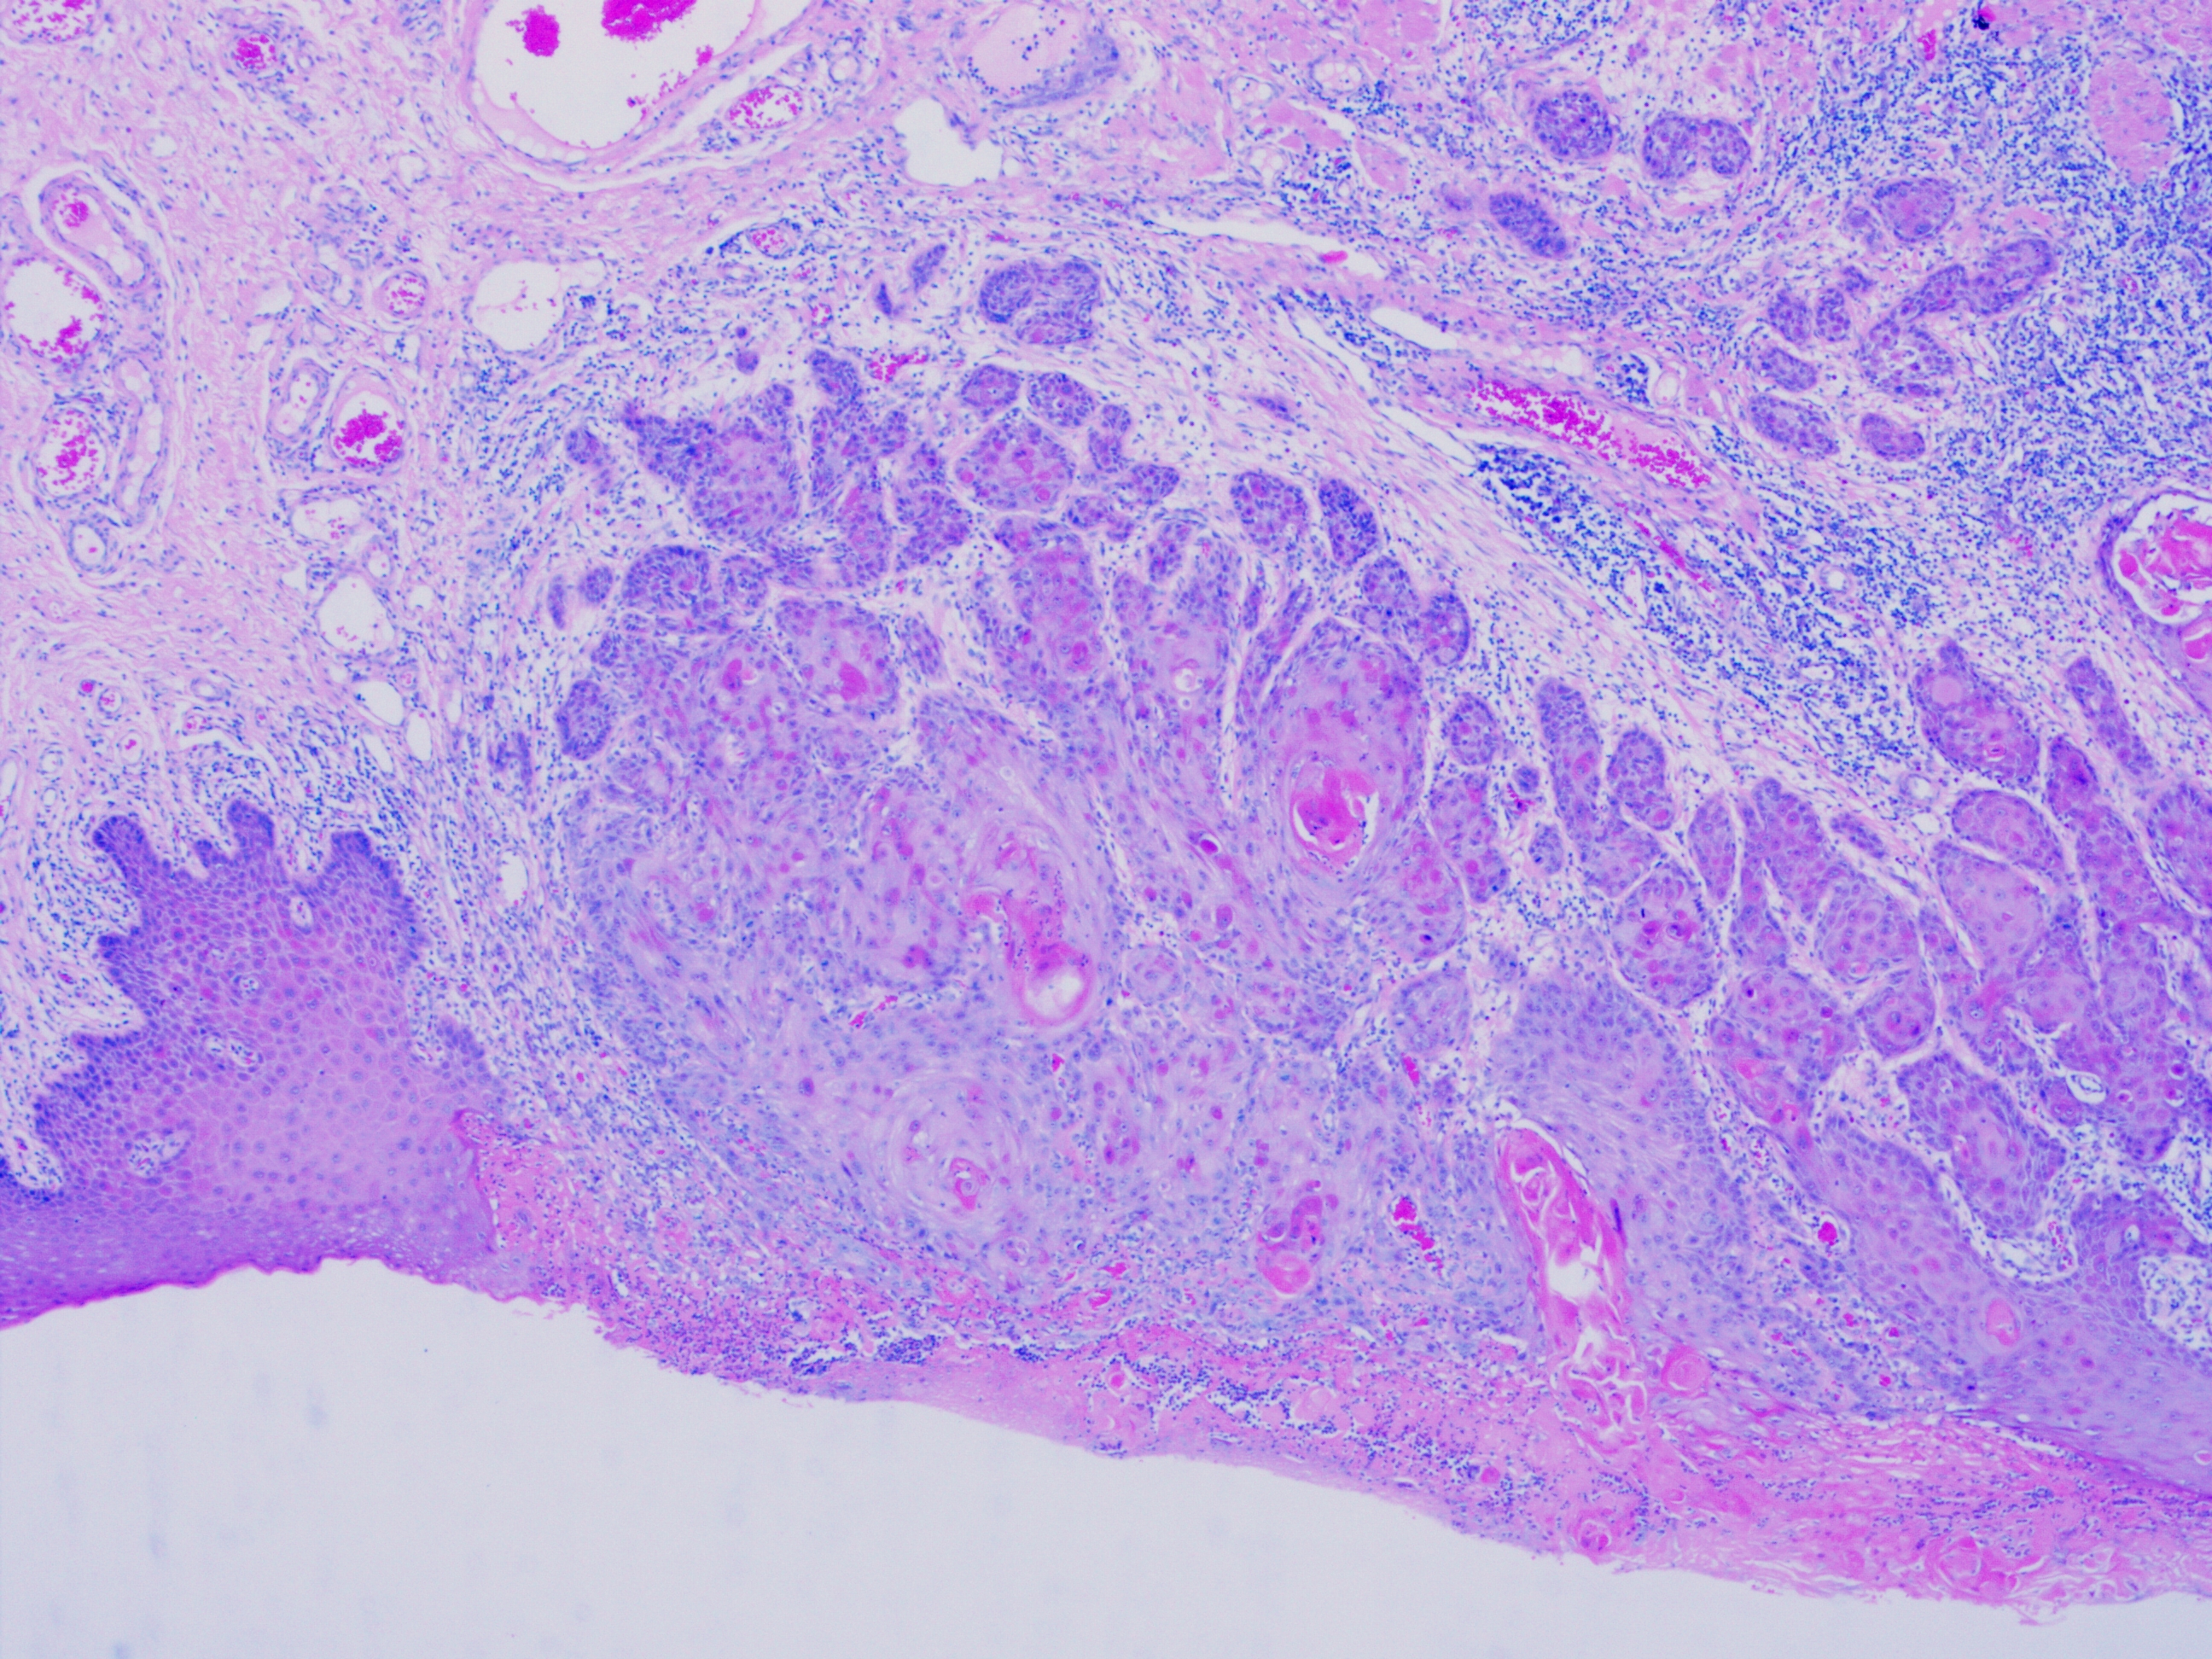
Above: 4× objective.
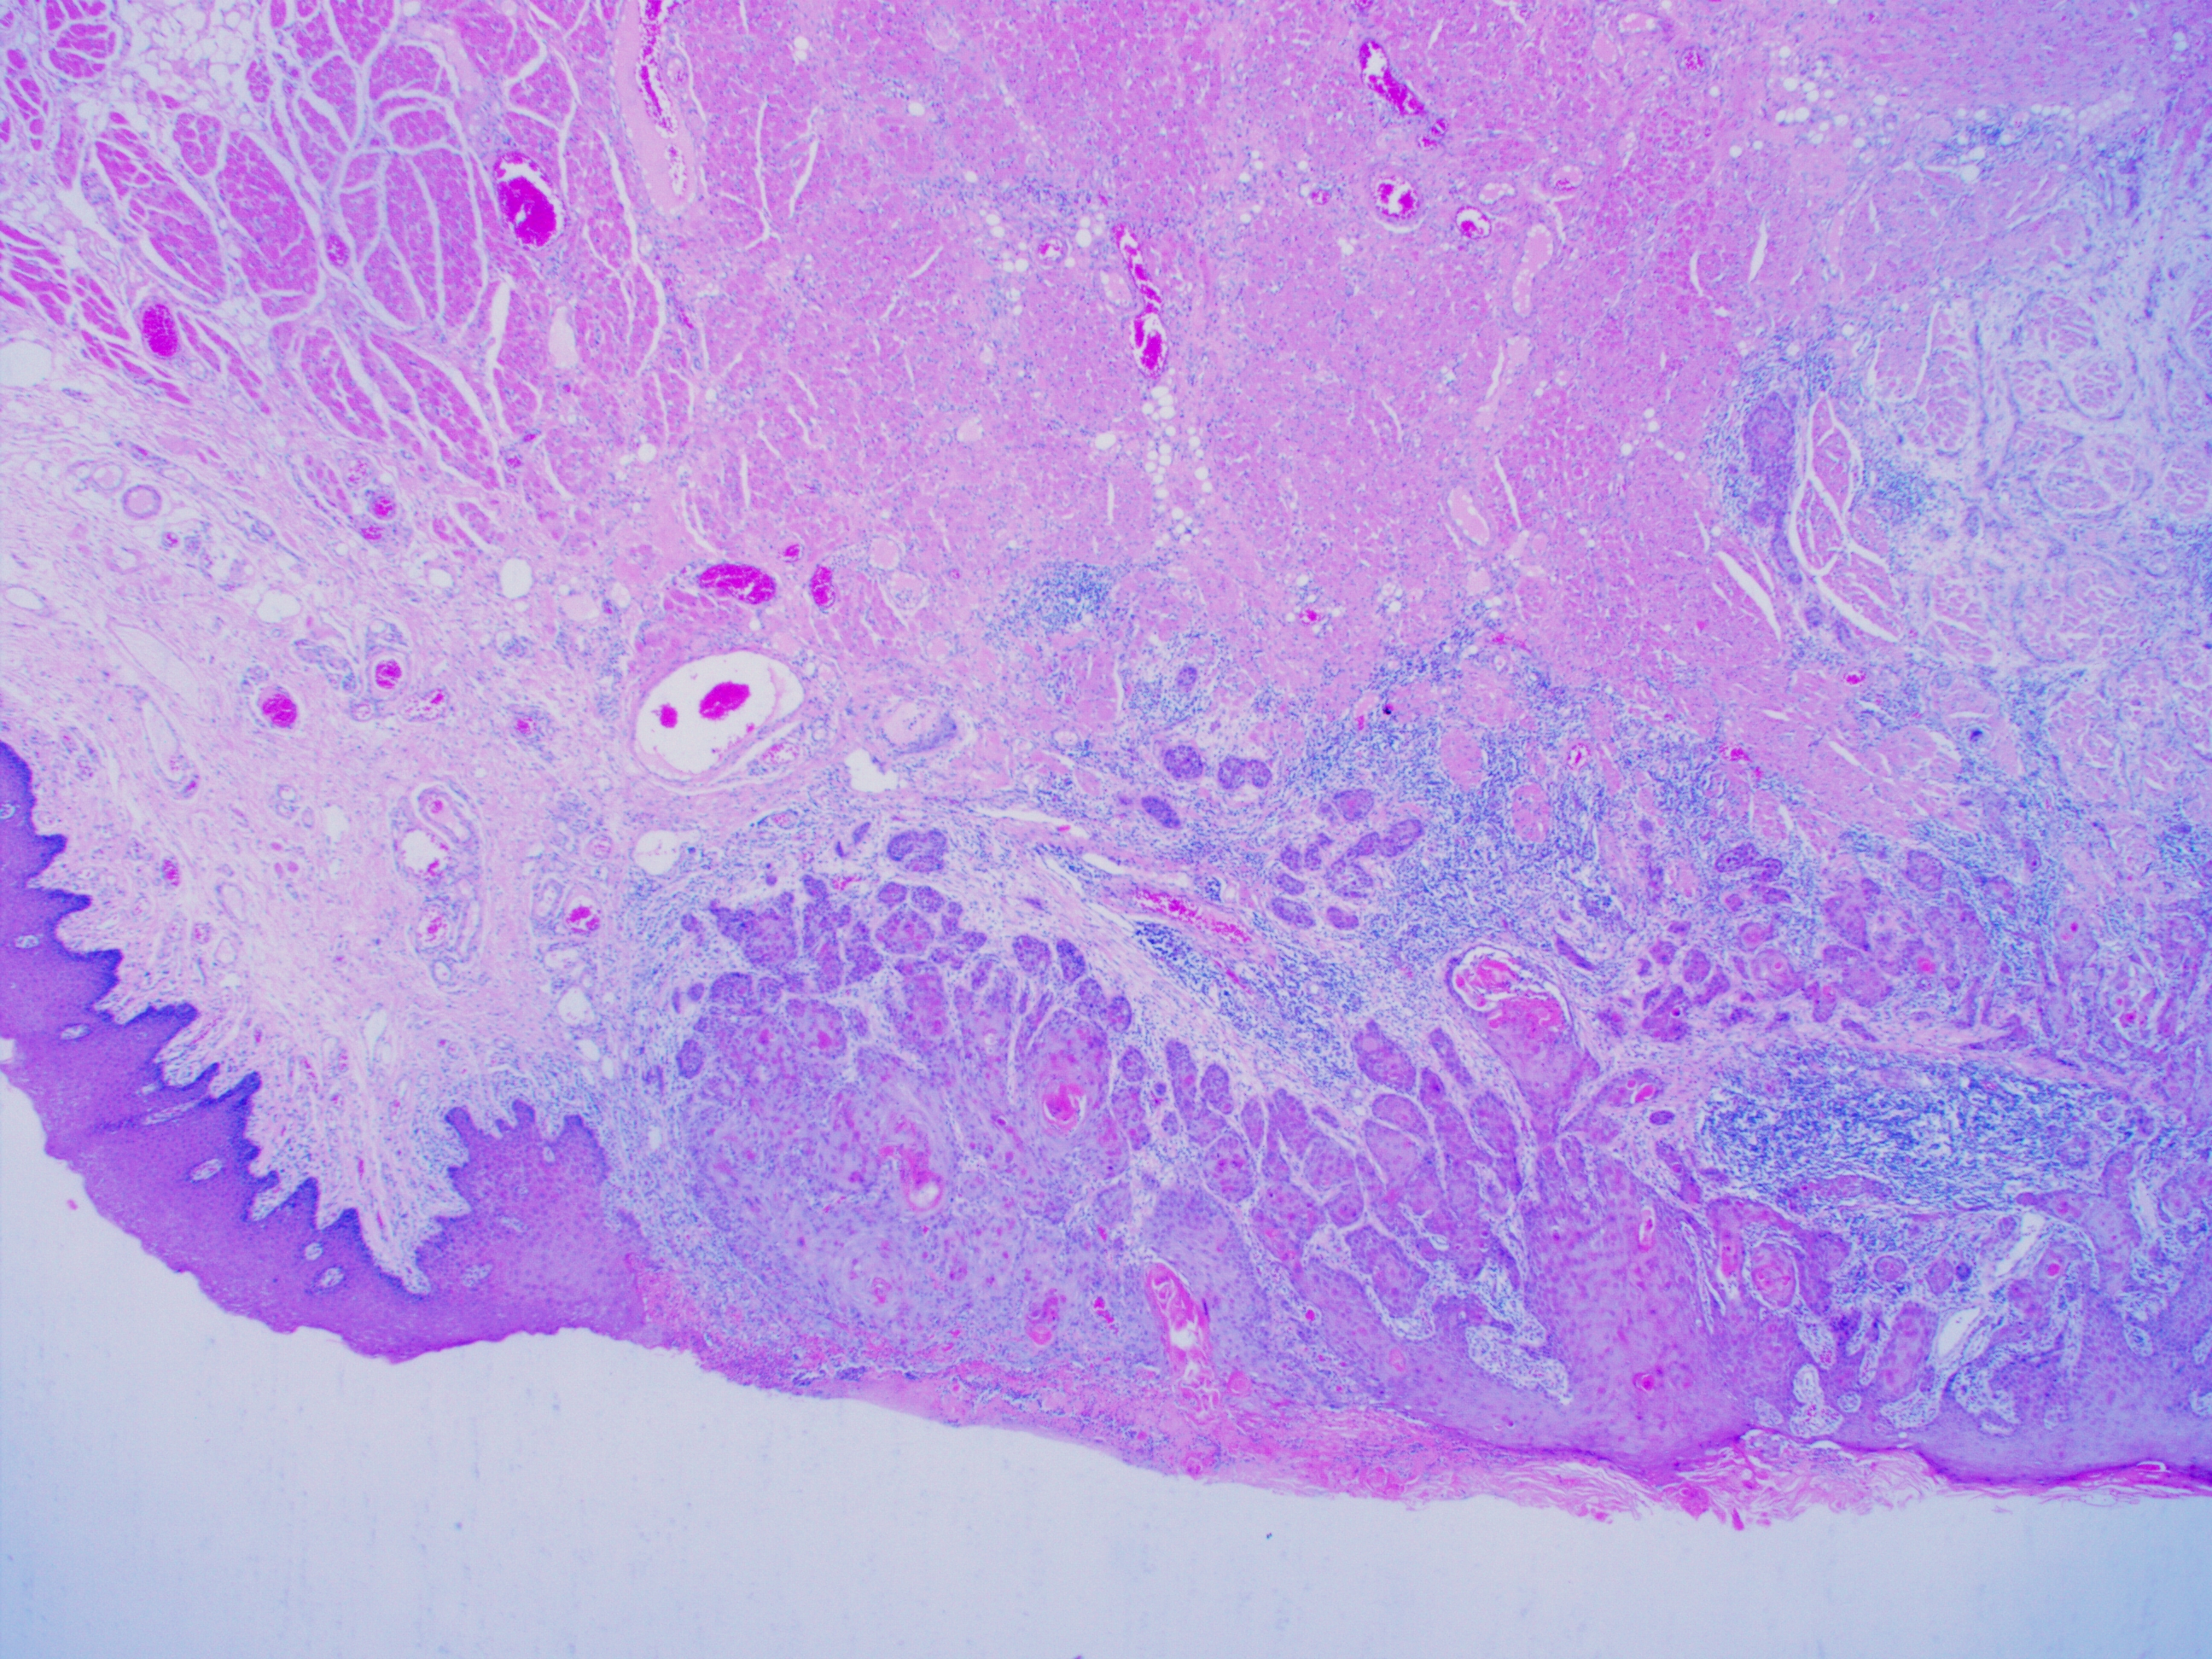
Above: 2× objective.
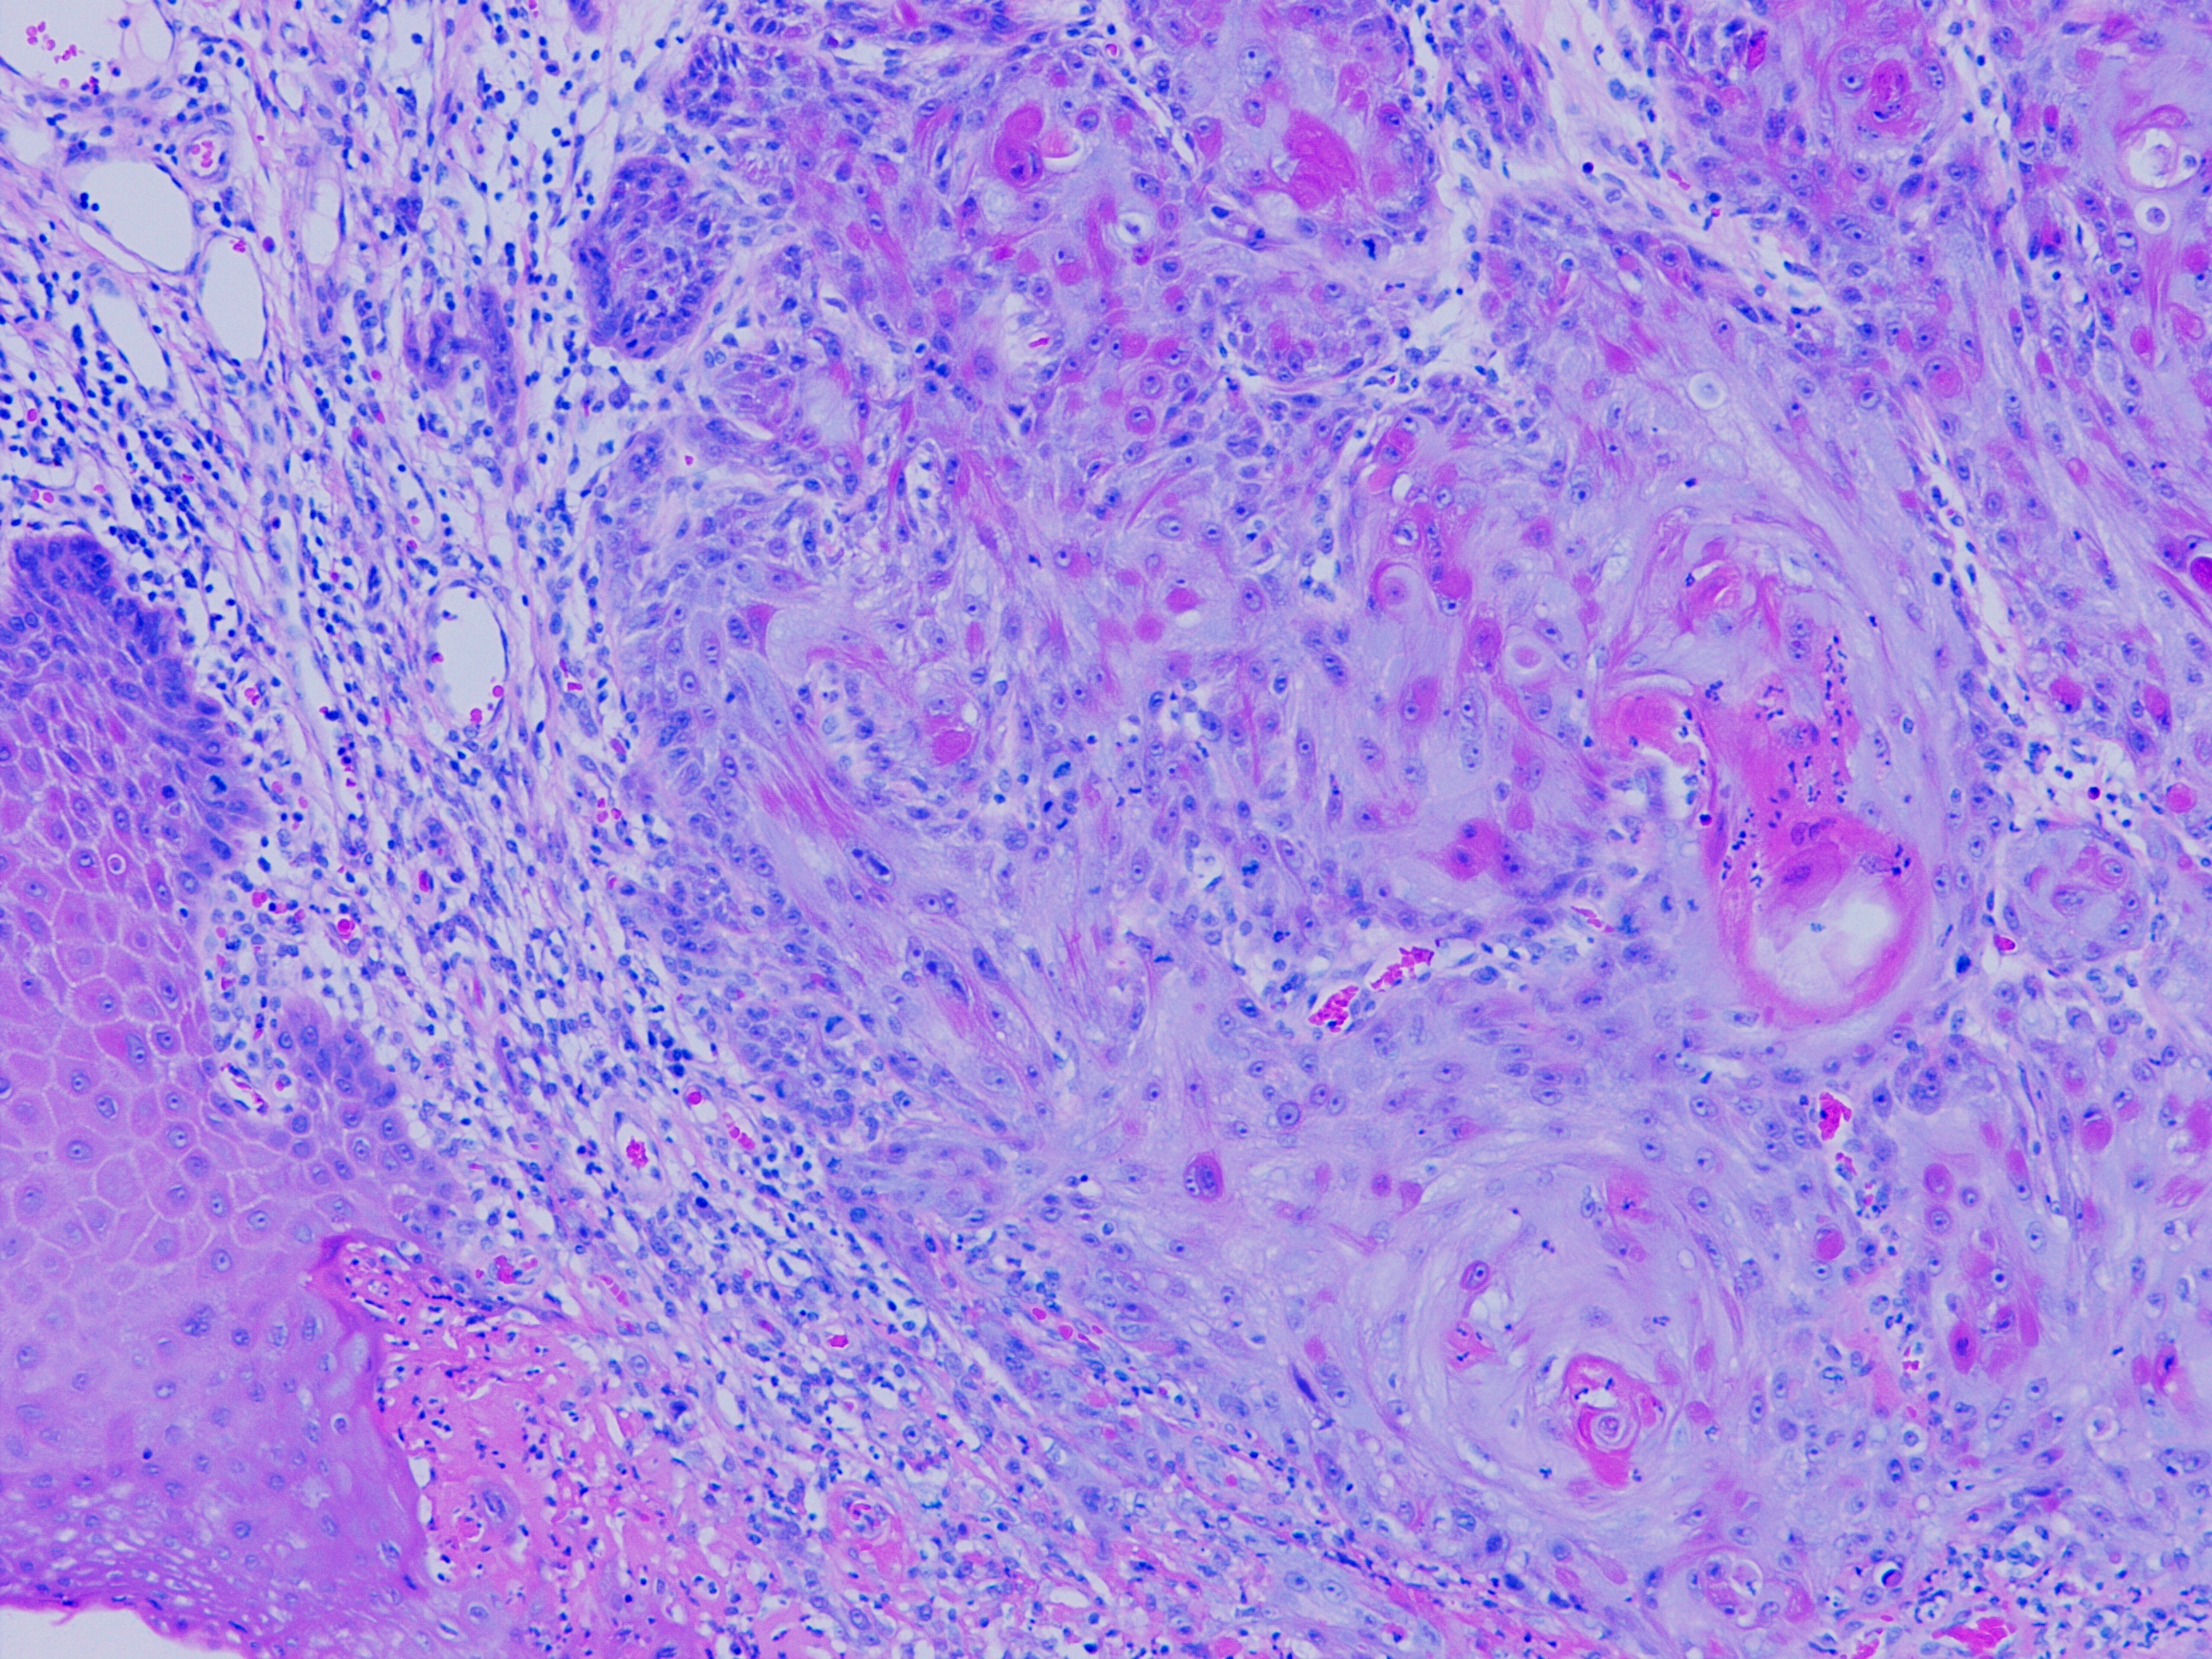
Above: 10× objective.
Histology of a lesion of the tongue (H&E). The pathologist photographed the lesion.
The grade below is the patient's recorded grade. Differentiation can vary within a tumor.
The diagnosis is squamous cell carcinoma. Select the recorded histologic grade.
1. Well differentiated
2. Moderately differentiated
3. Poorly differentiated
Moderately differentiated (option 2).